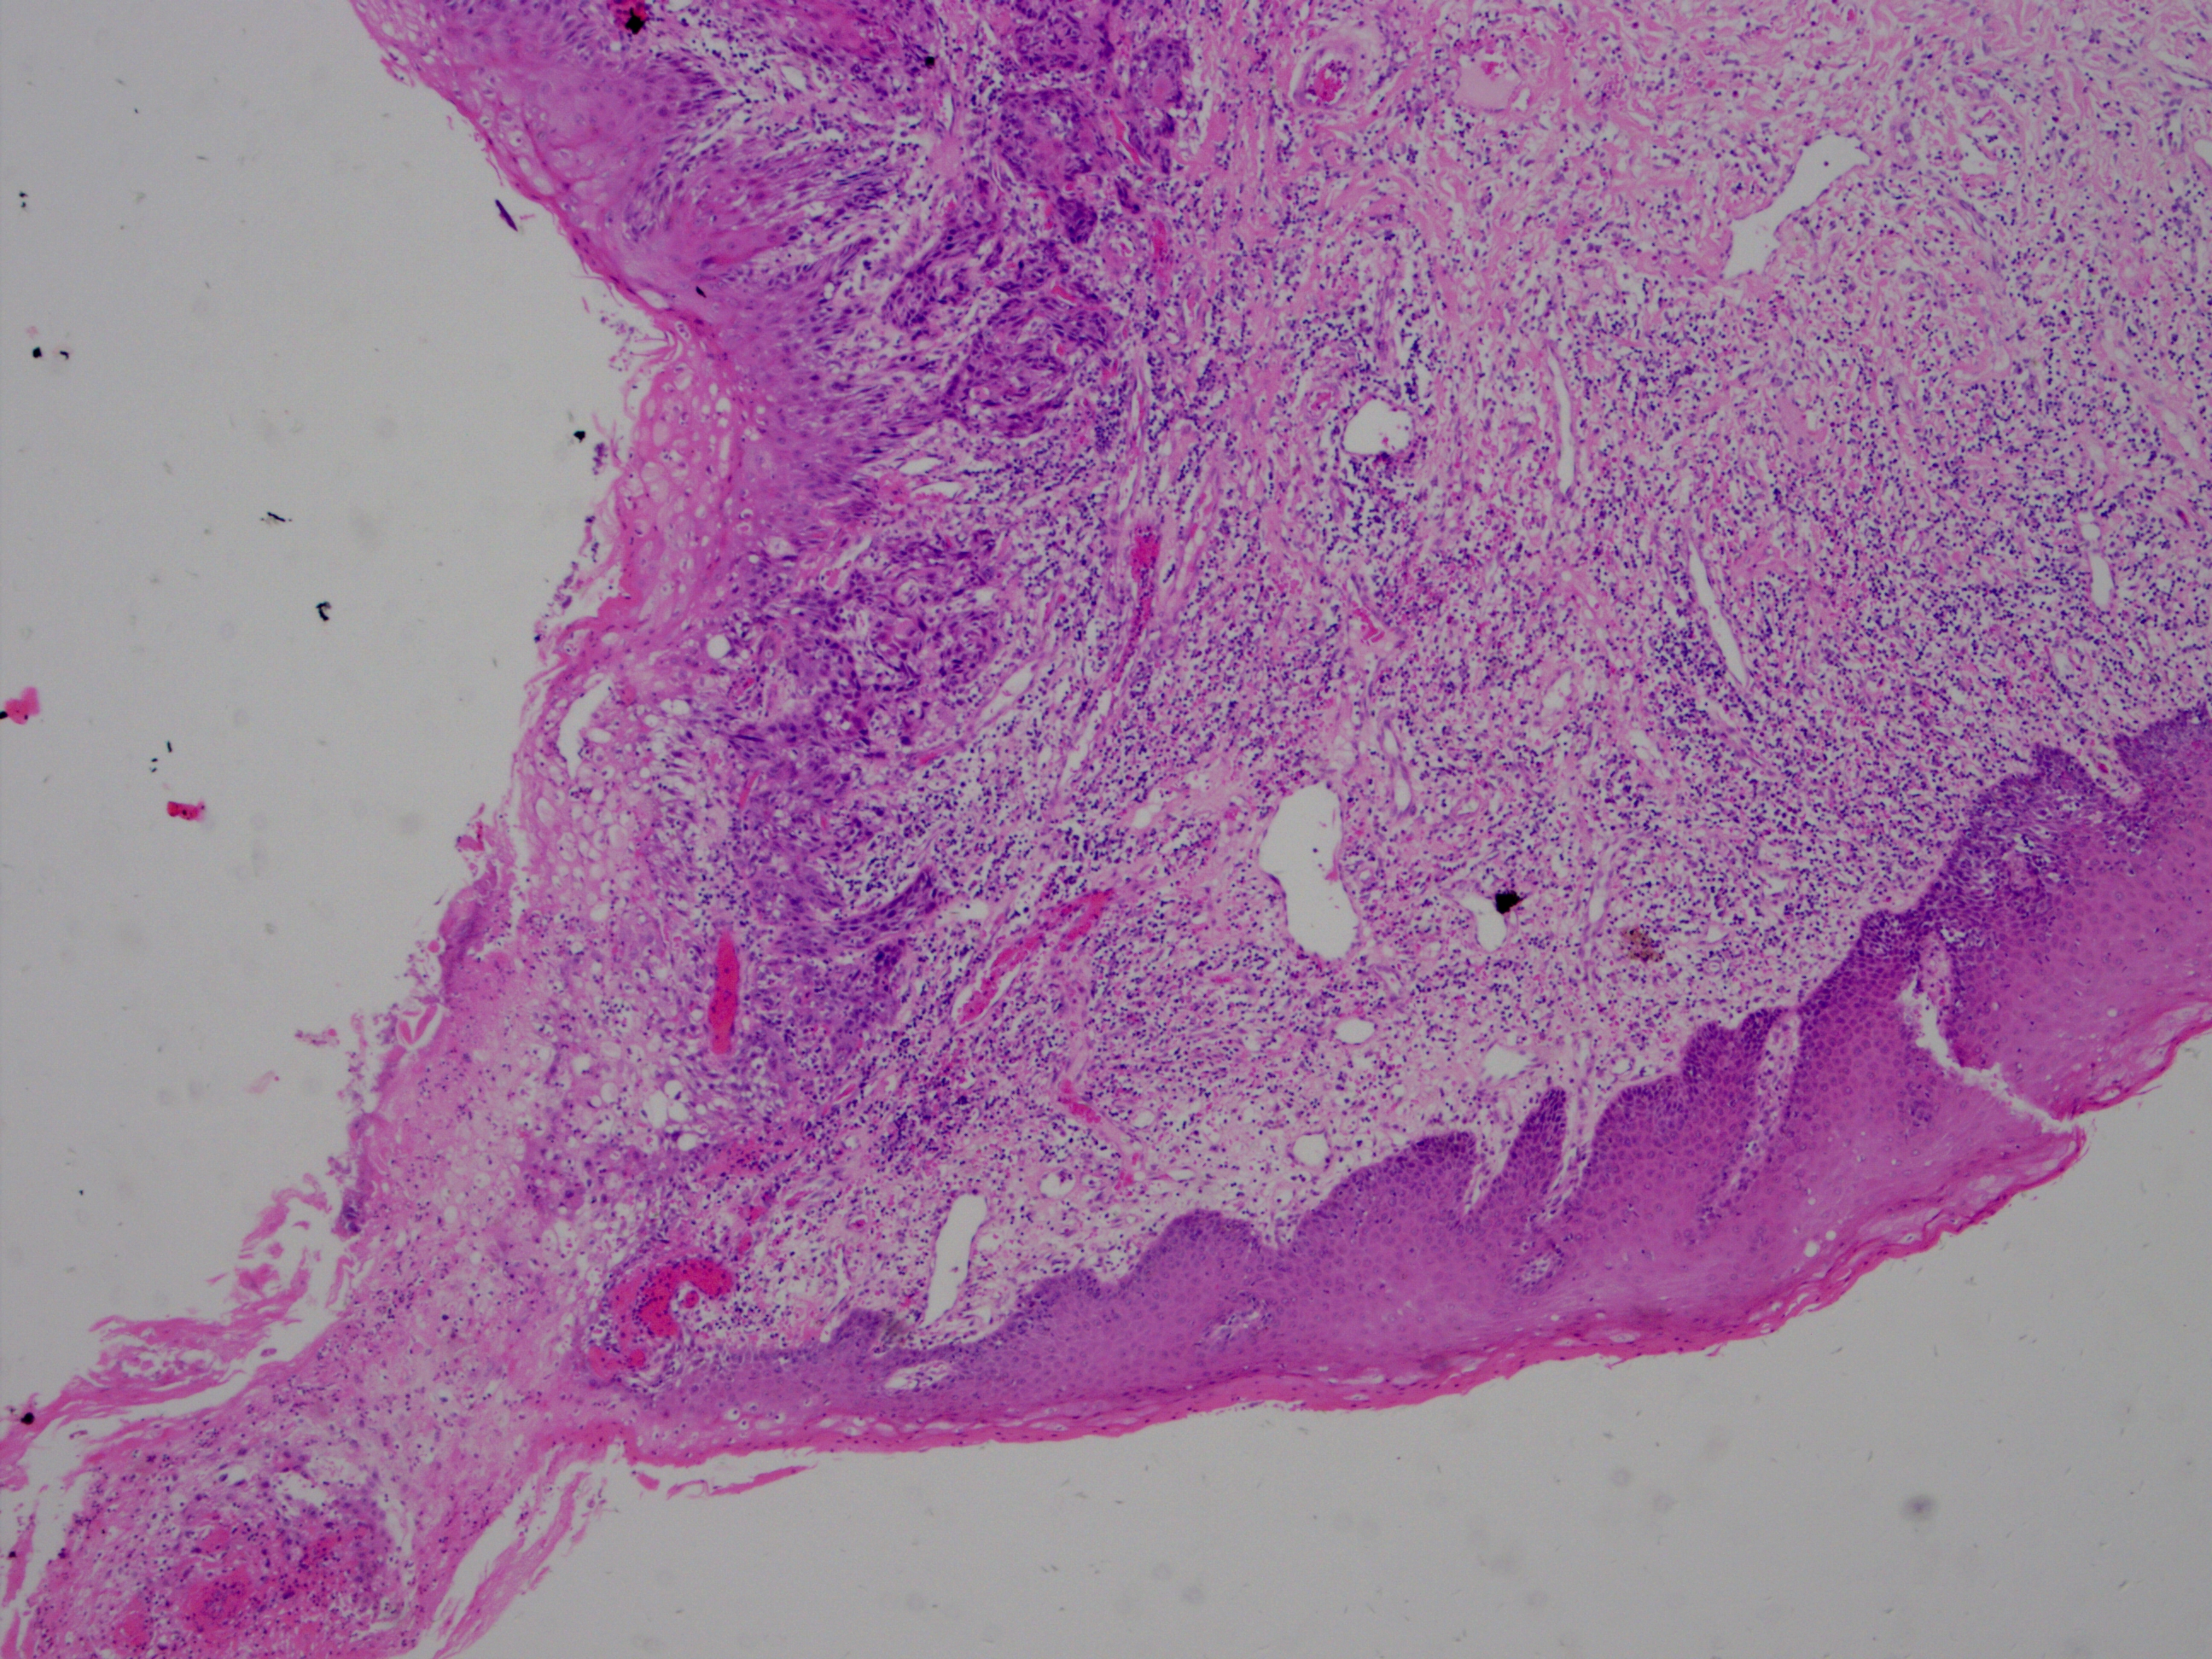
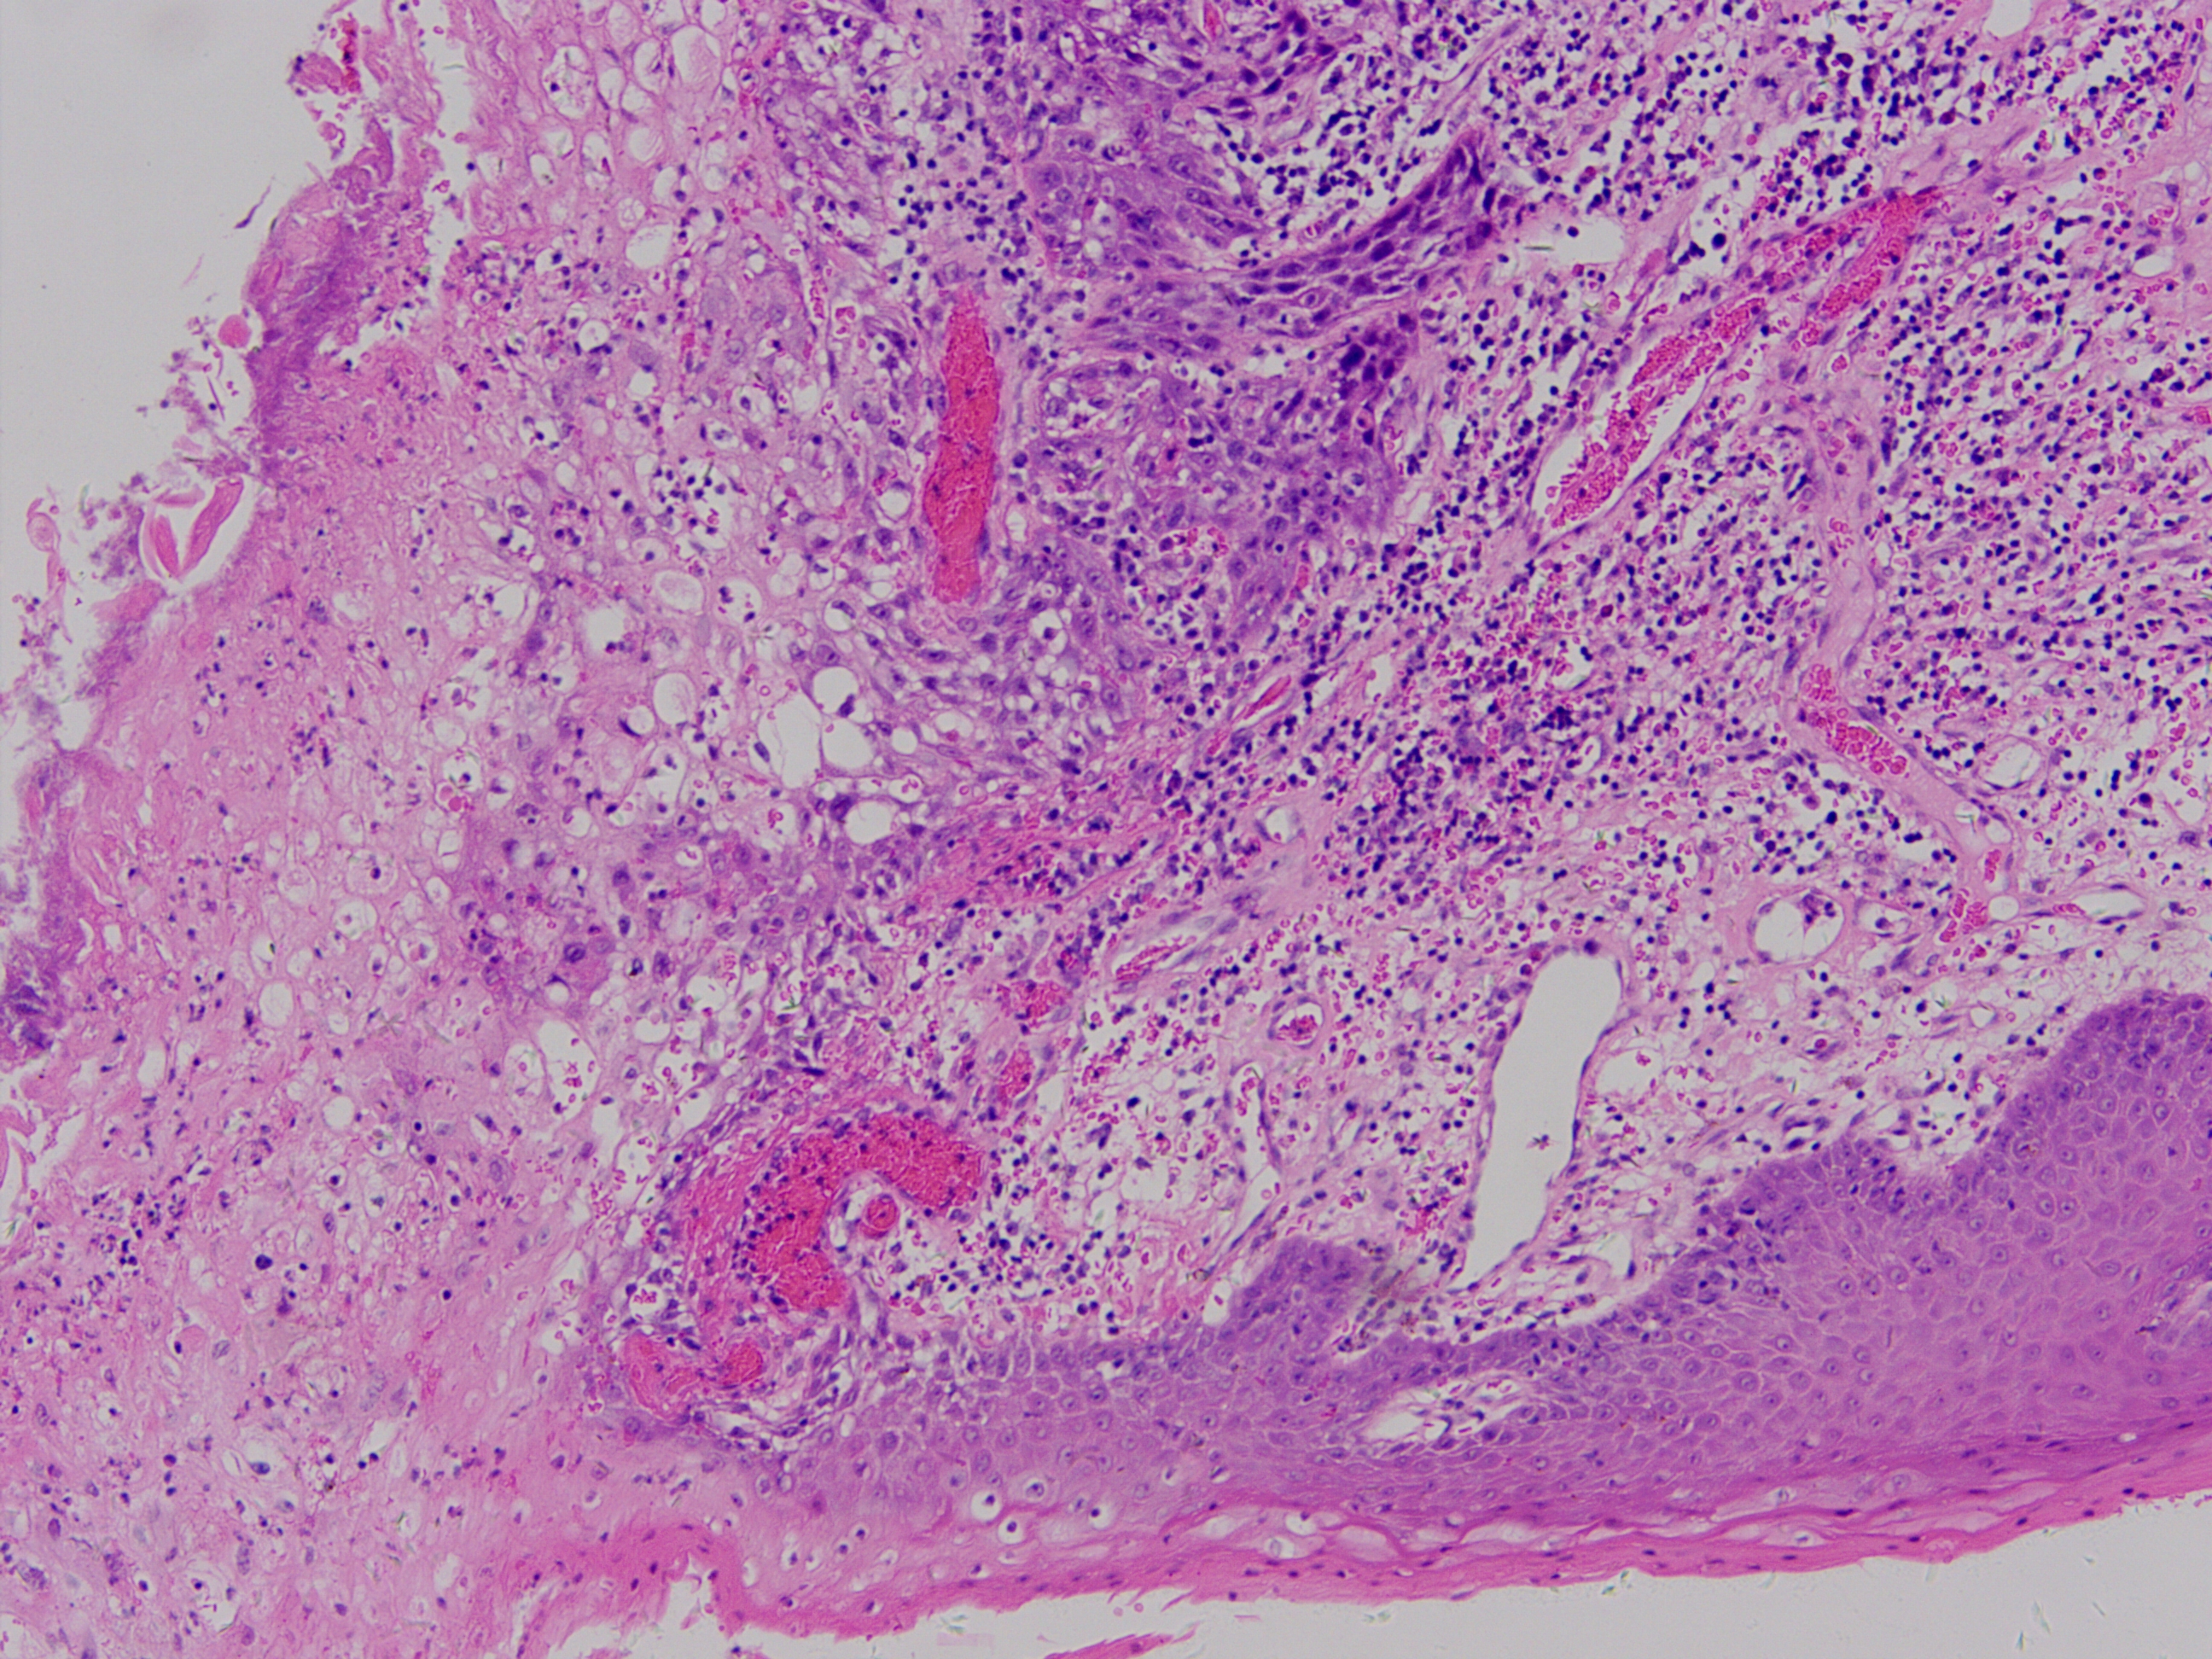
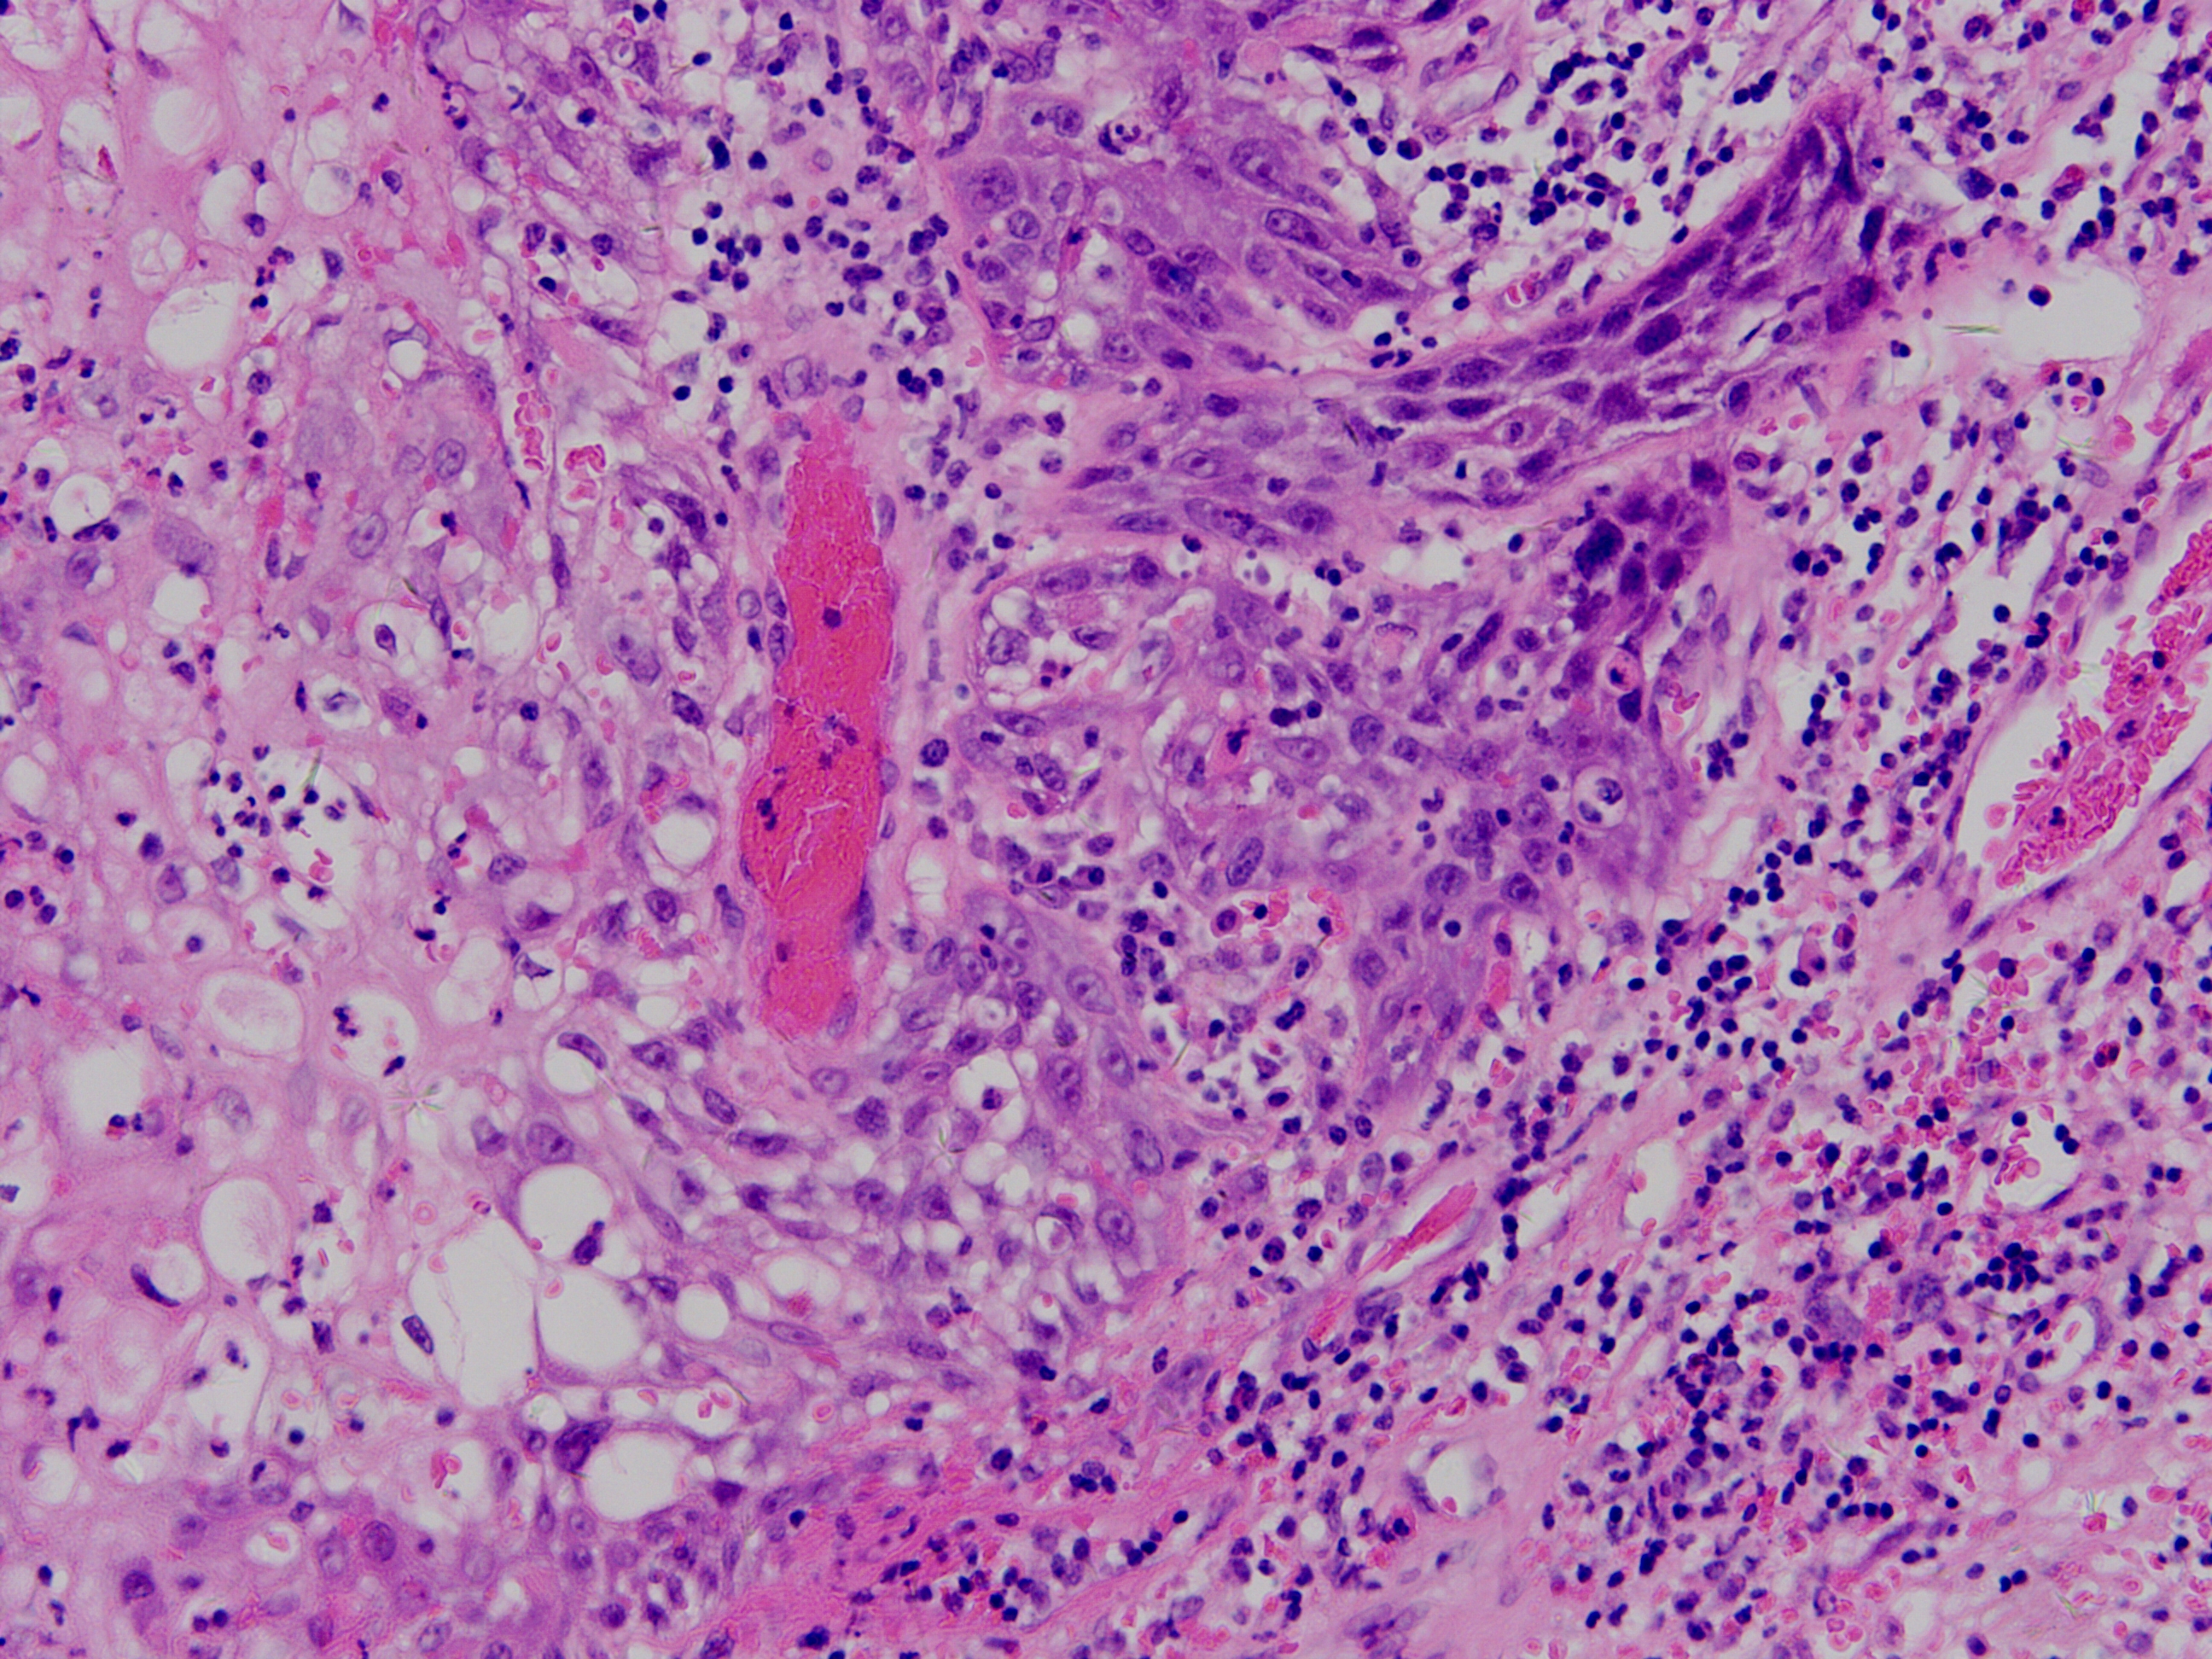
Formalin-fixed, paraffin-embedded tissue from the gingiva or jaw, stained with H&E; three views of one area from the tumor with objectives of 4×, 10× and 20×, in that order.
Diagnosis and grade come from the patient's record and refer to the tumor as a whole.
{"diagnosis": "oral squamous cell carcinoma", "differentiation": "moderately differentiated"}